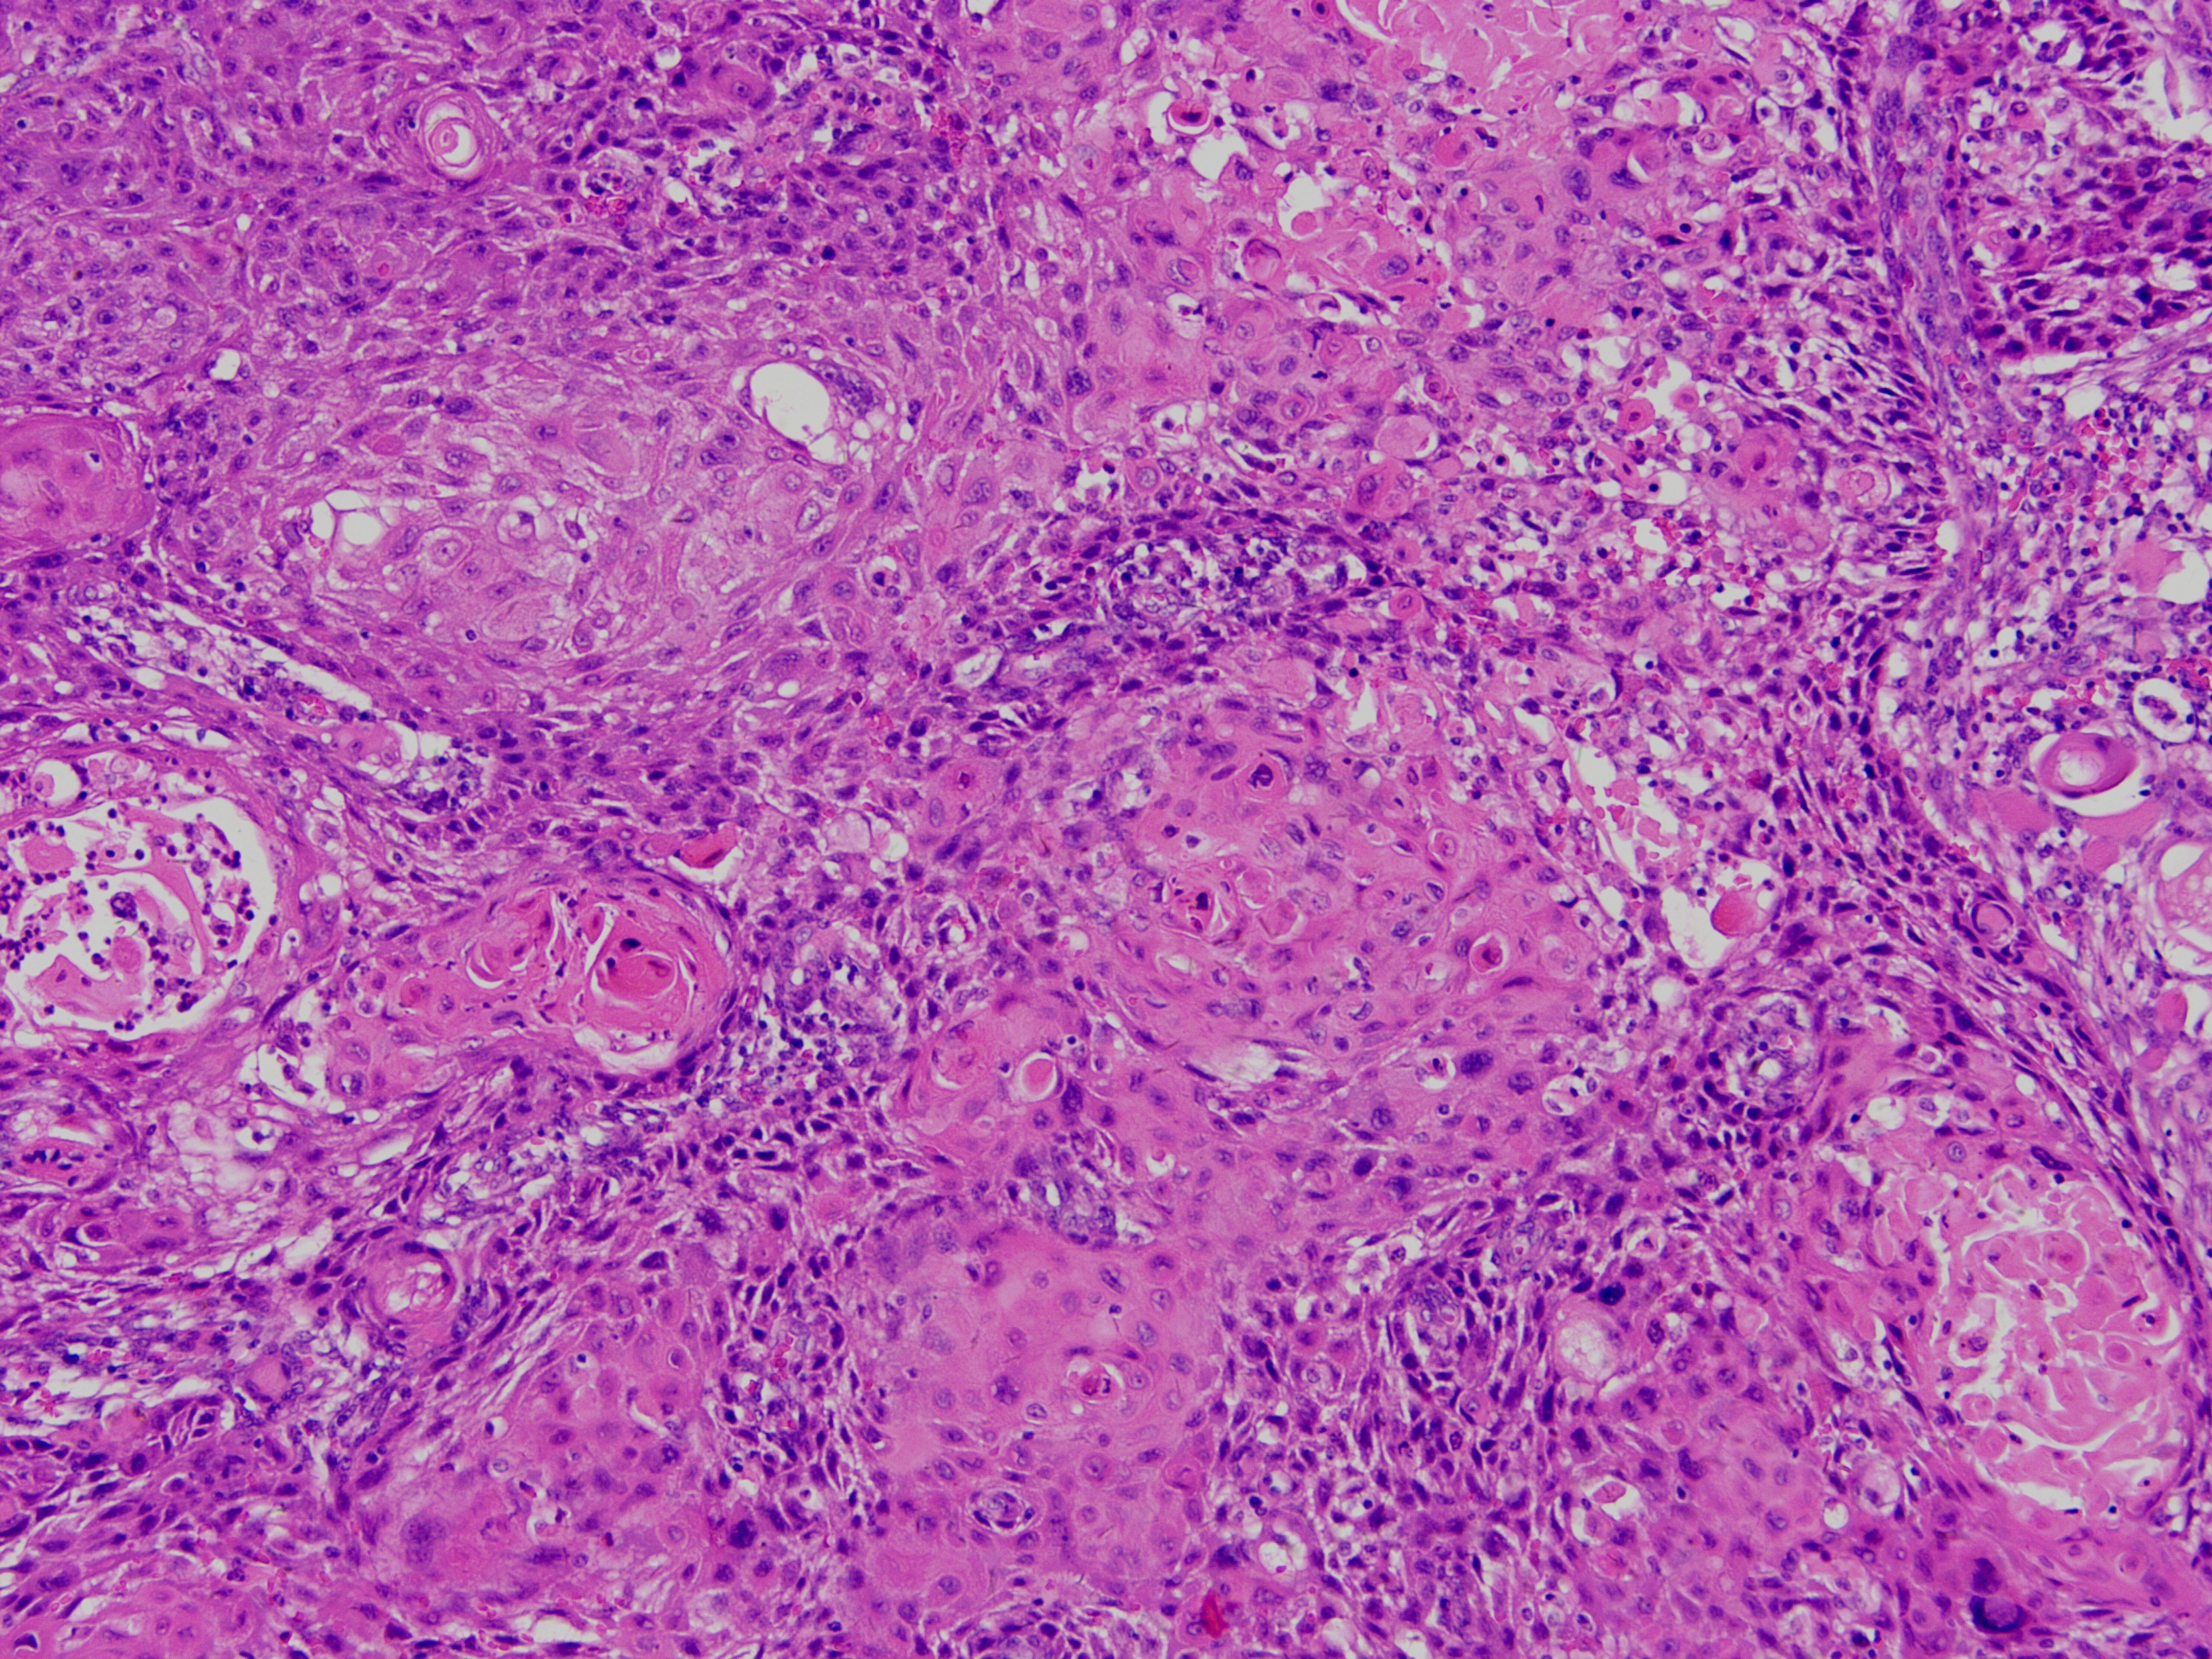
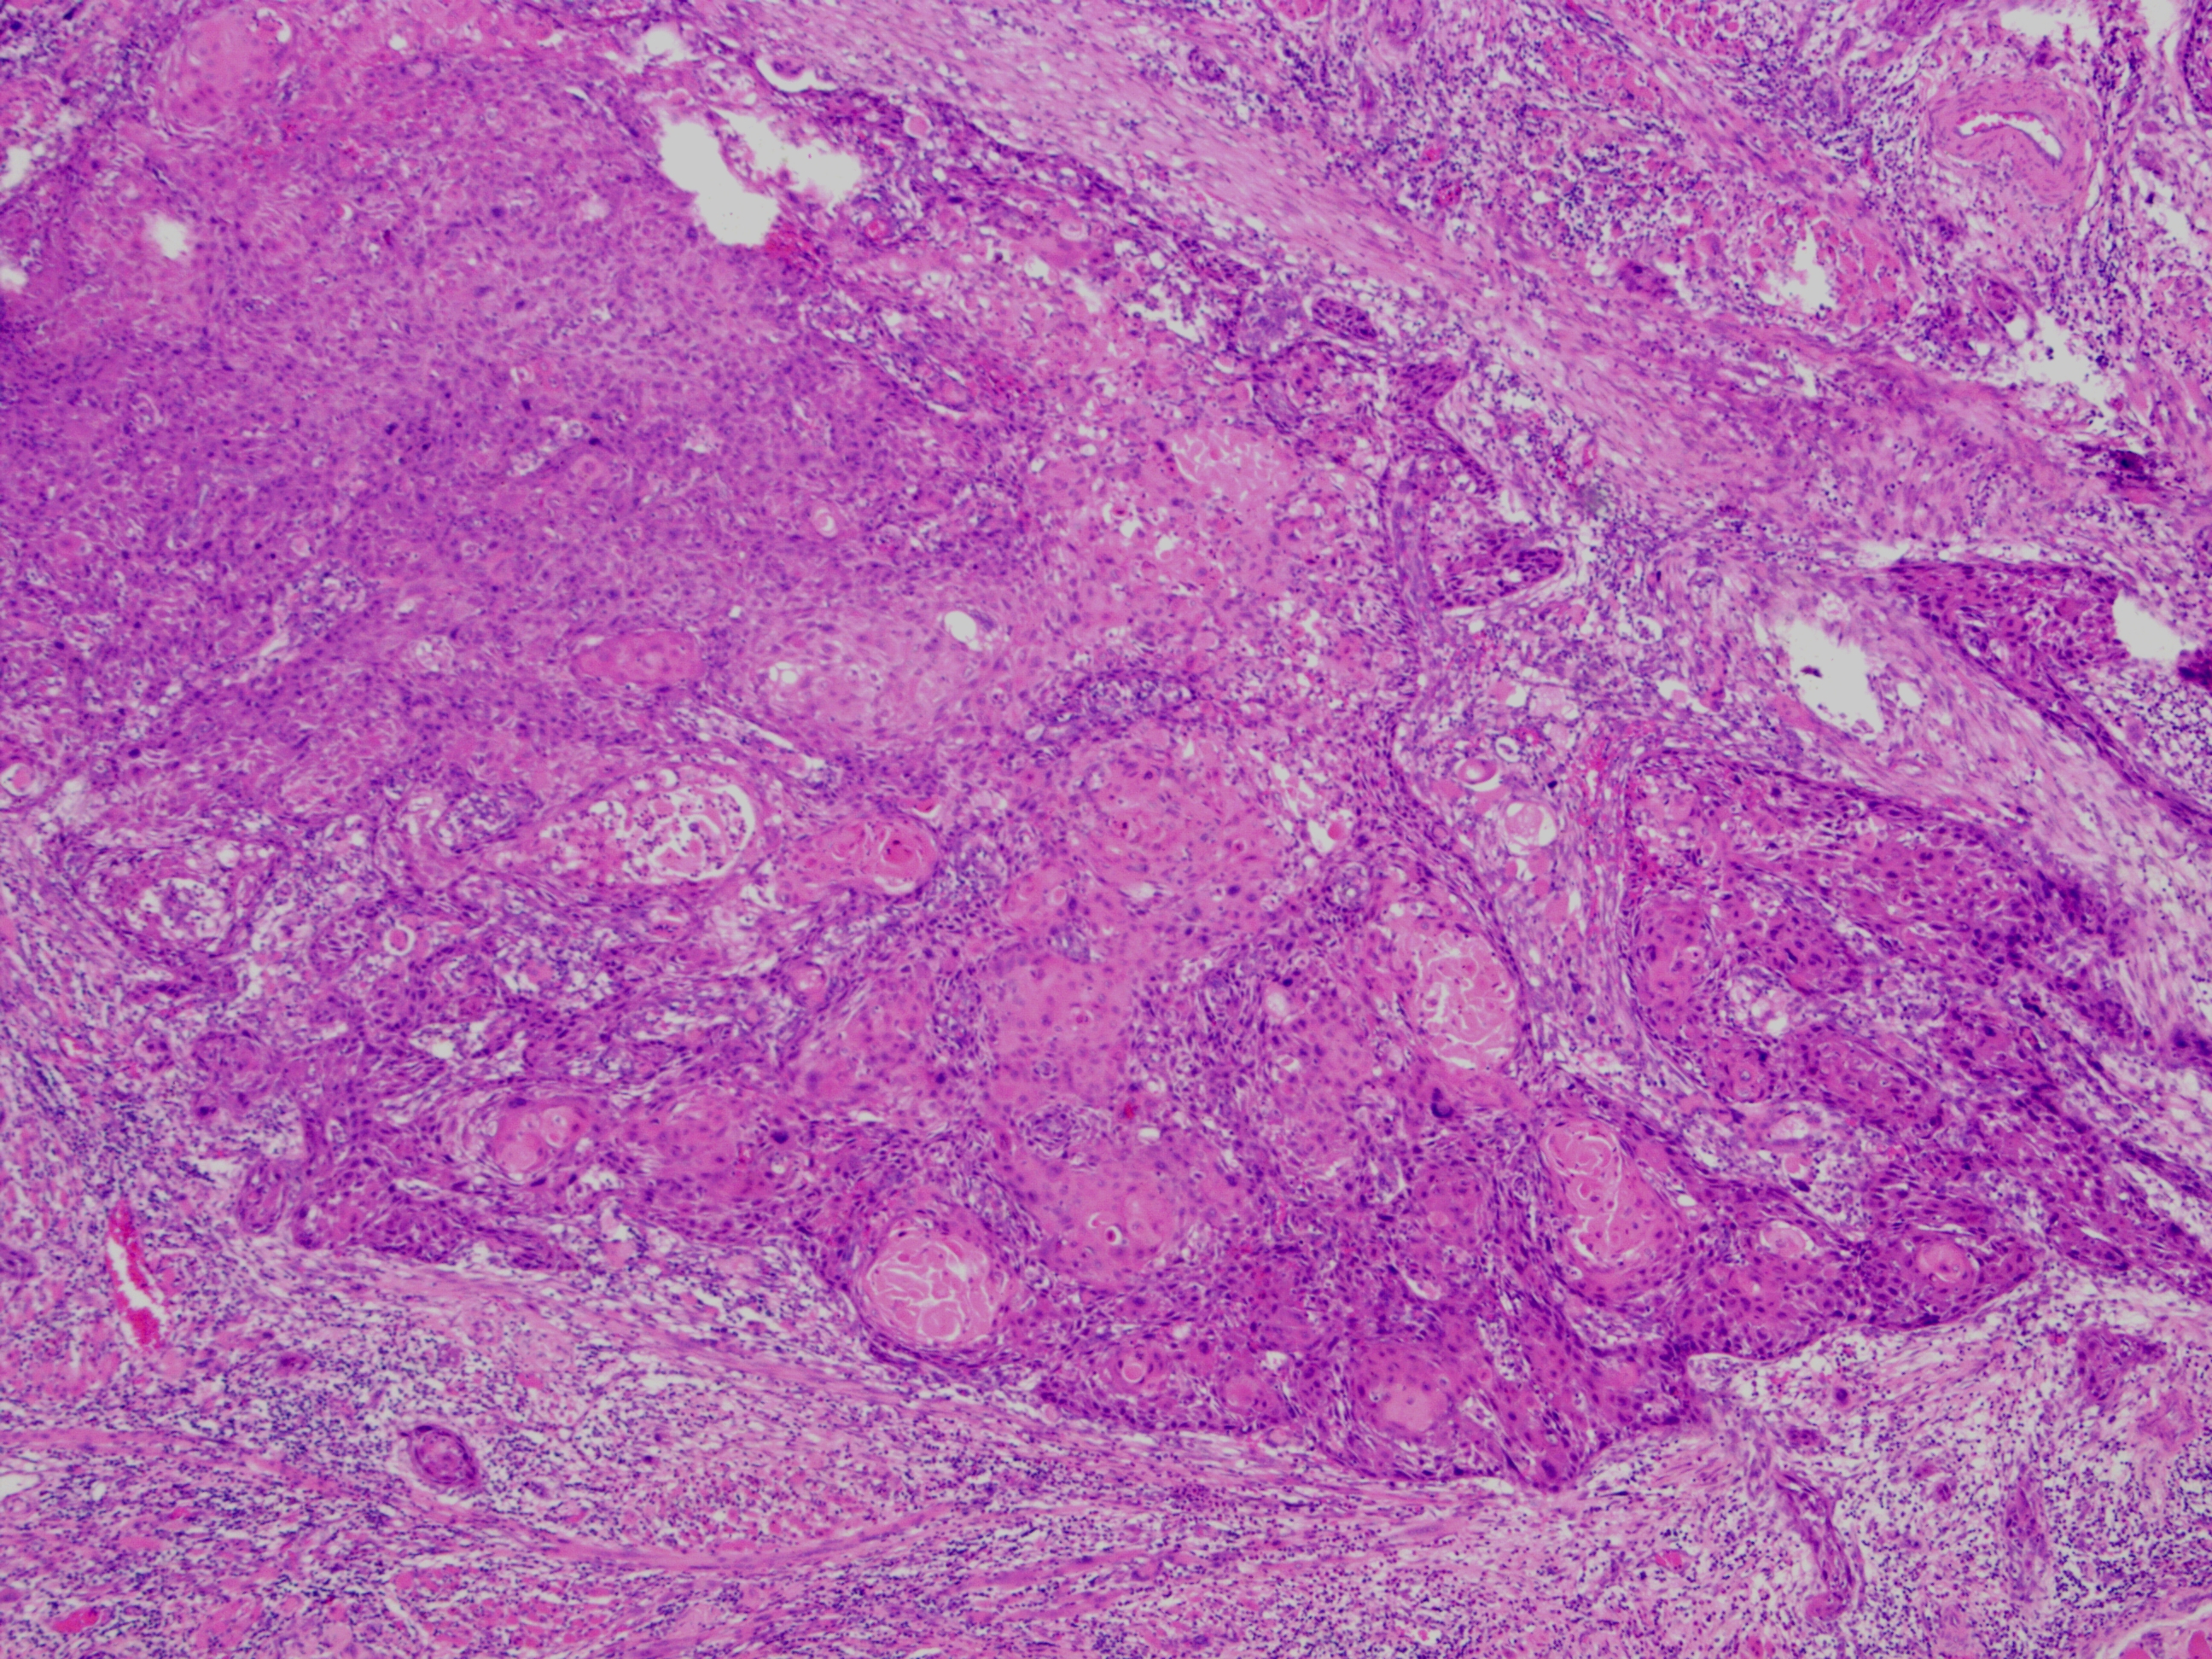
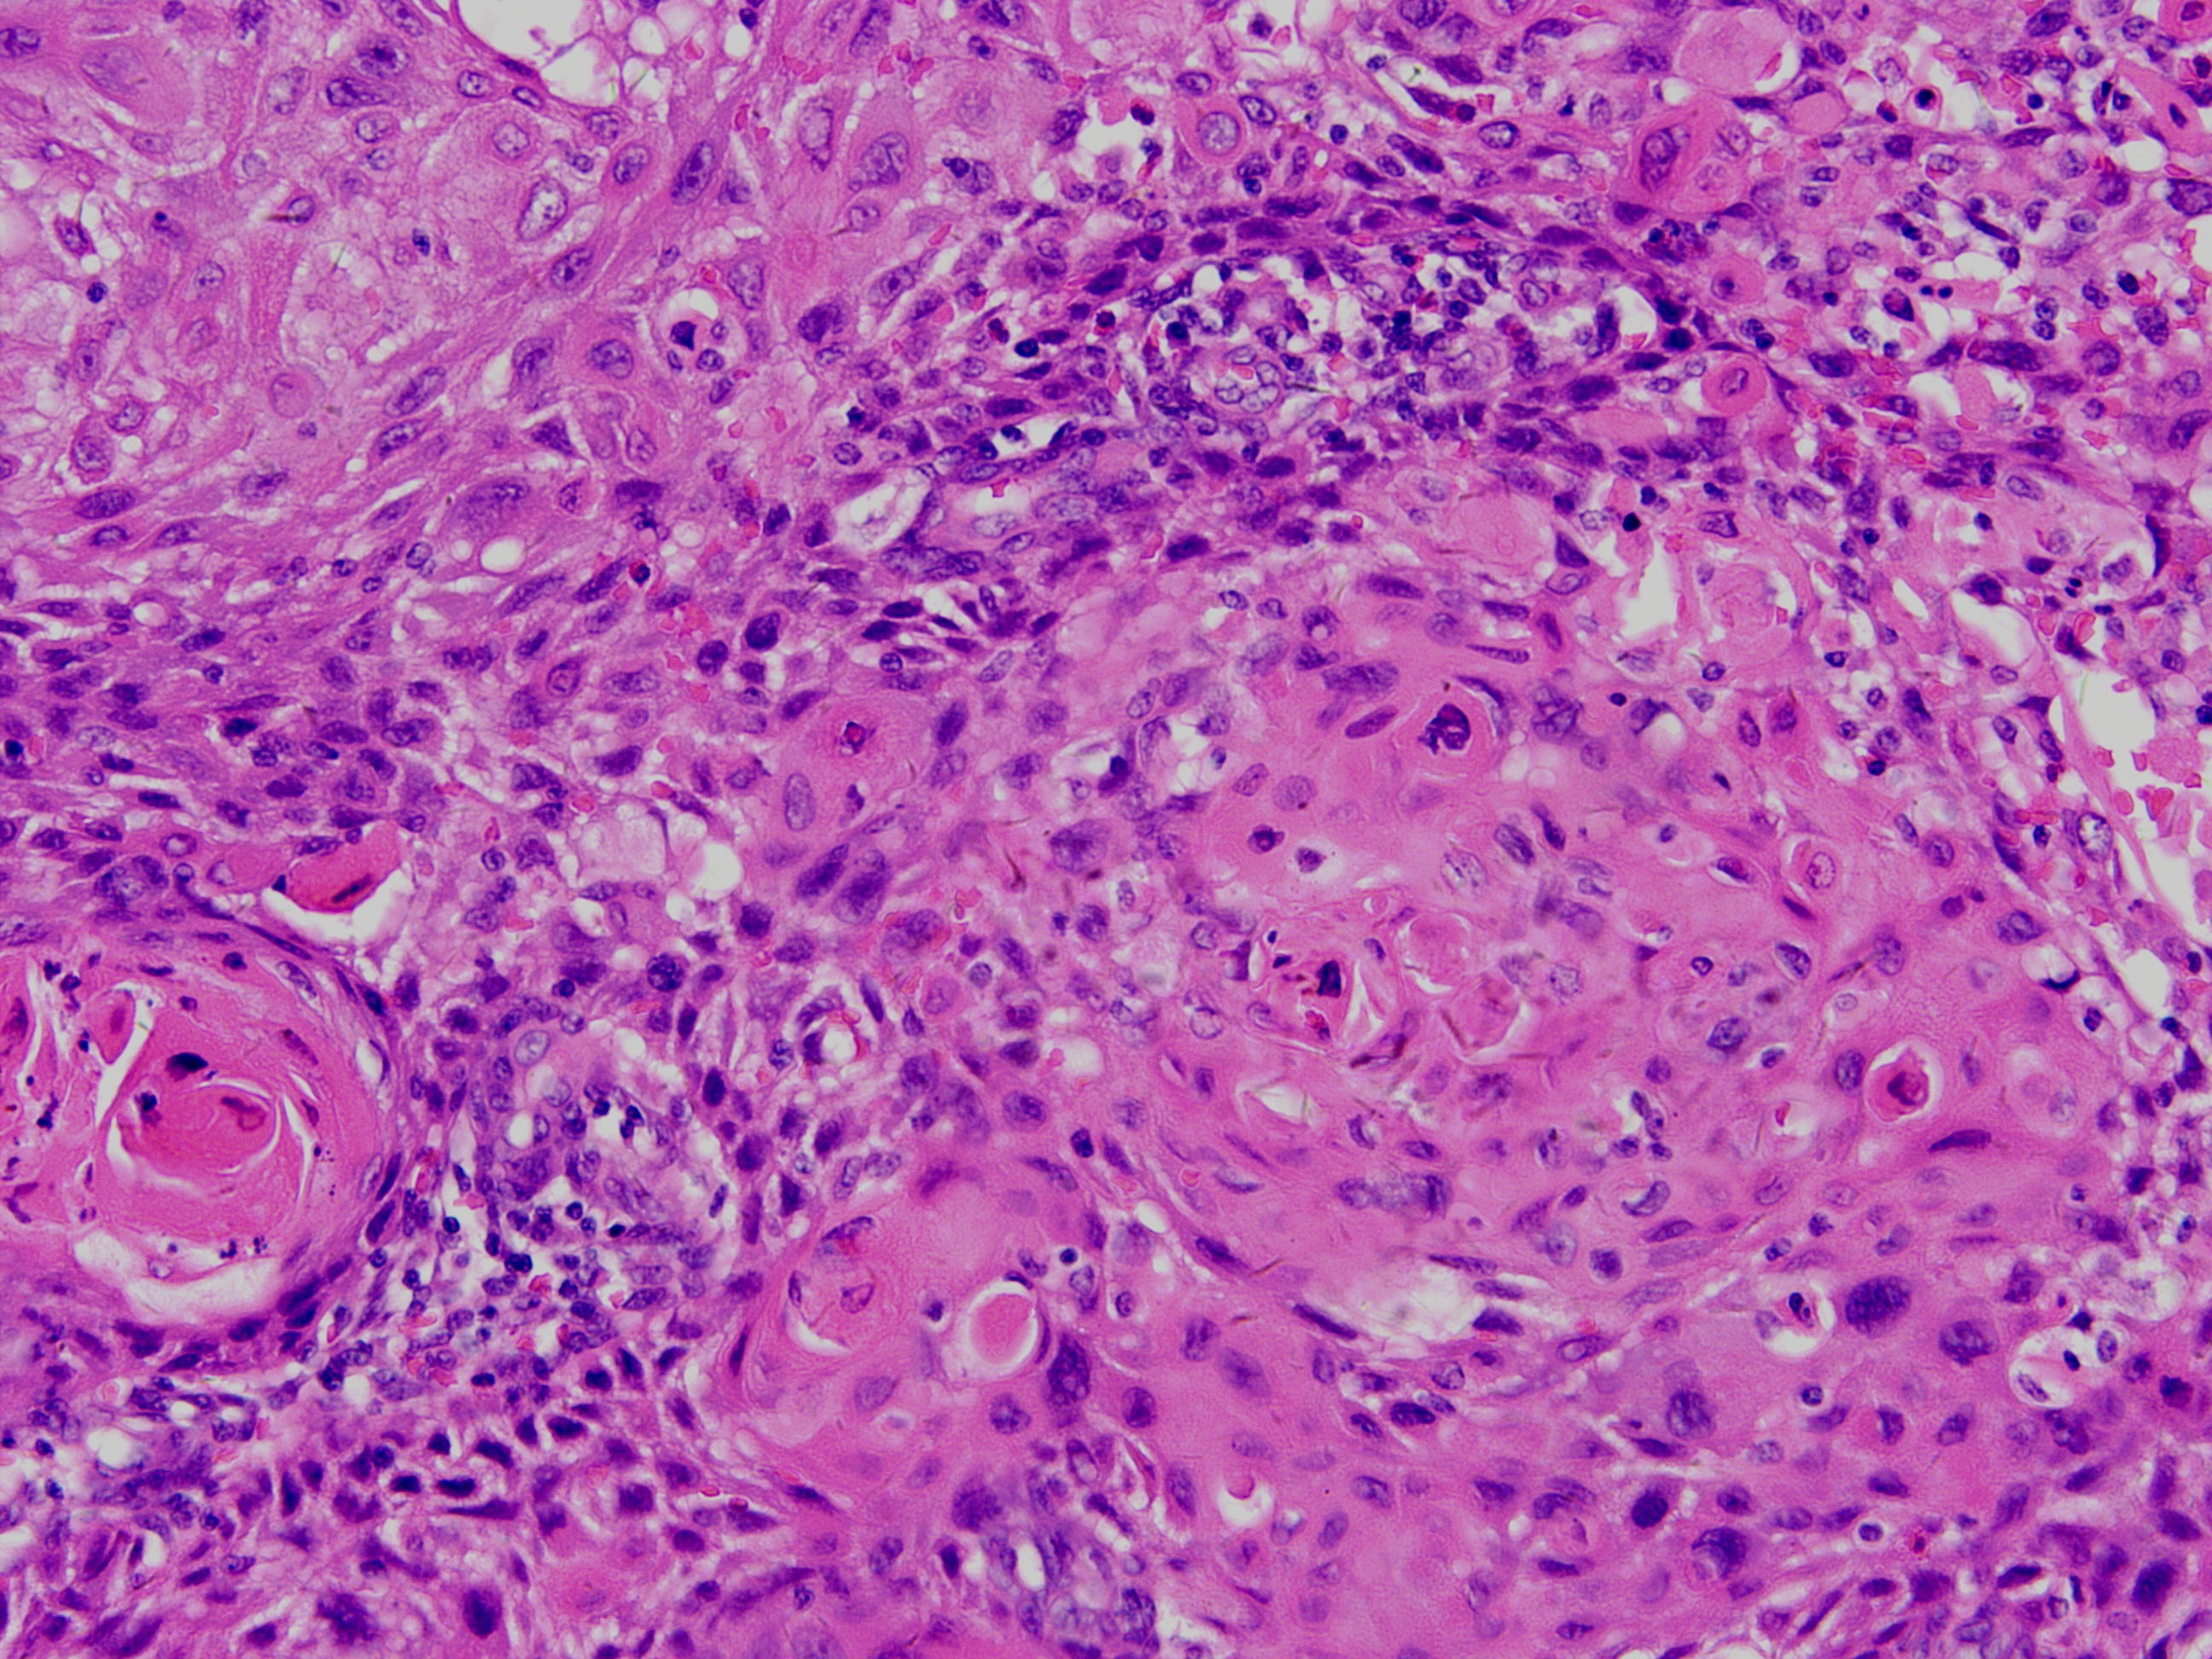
Histology of a lesion of the tongue (H&E). The pathologist photographed the center of the lesion at ×100, ×40 and ×200, in that order.
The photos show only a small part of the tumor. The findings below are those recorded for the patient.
The patient's tumor was reported as moderately differentiated squamous cell carcinoma (G2). Recorded findings include vascular invasion and metastasis to head and neck lymph nodes. The record shows no perineural invasion. The record gives the resection margin as clear of tumor.